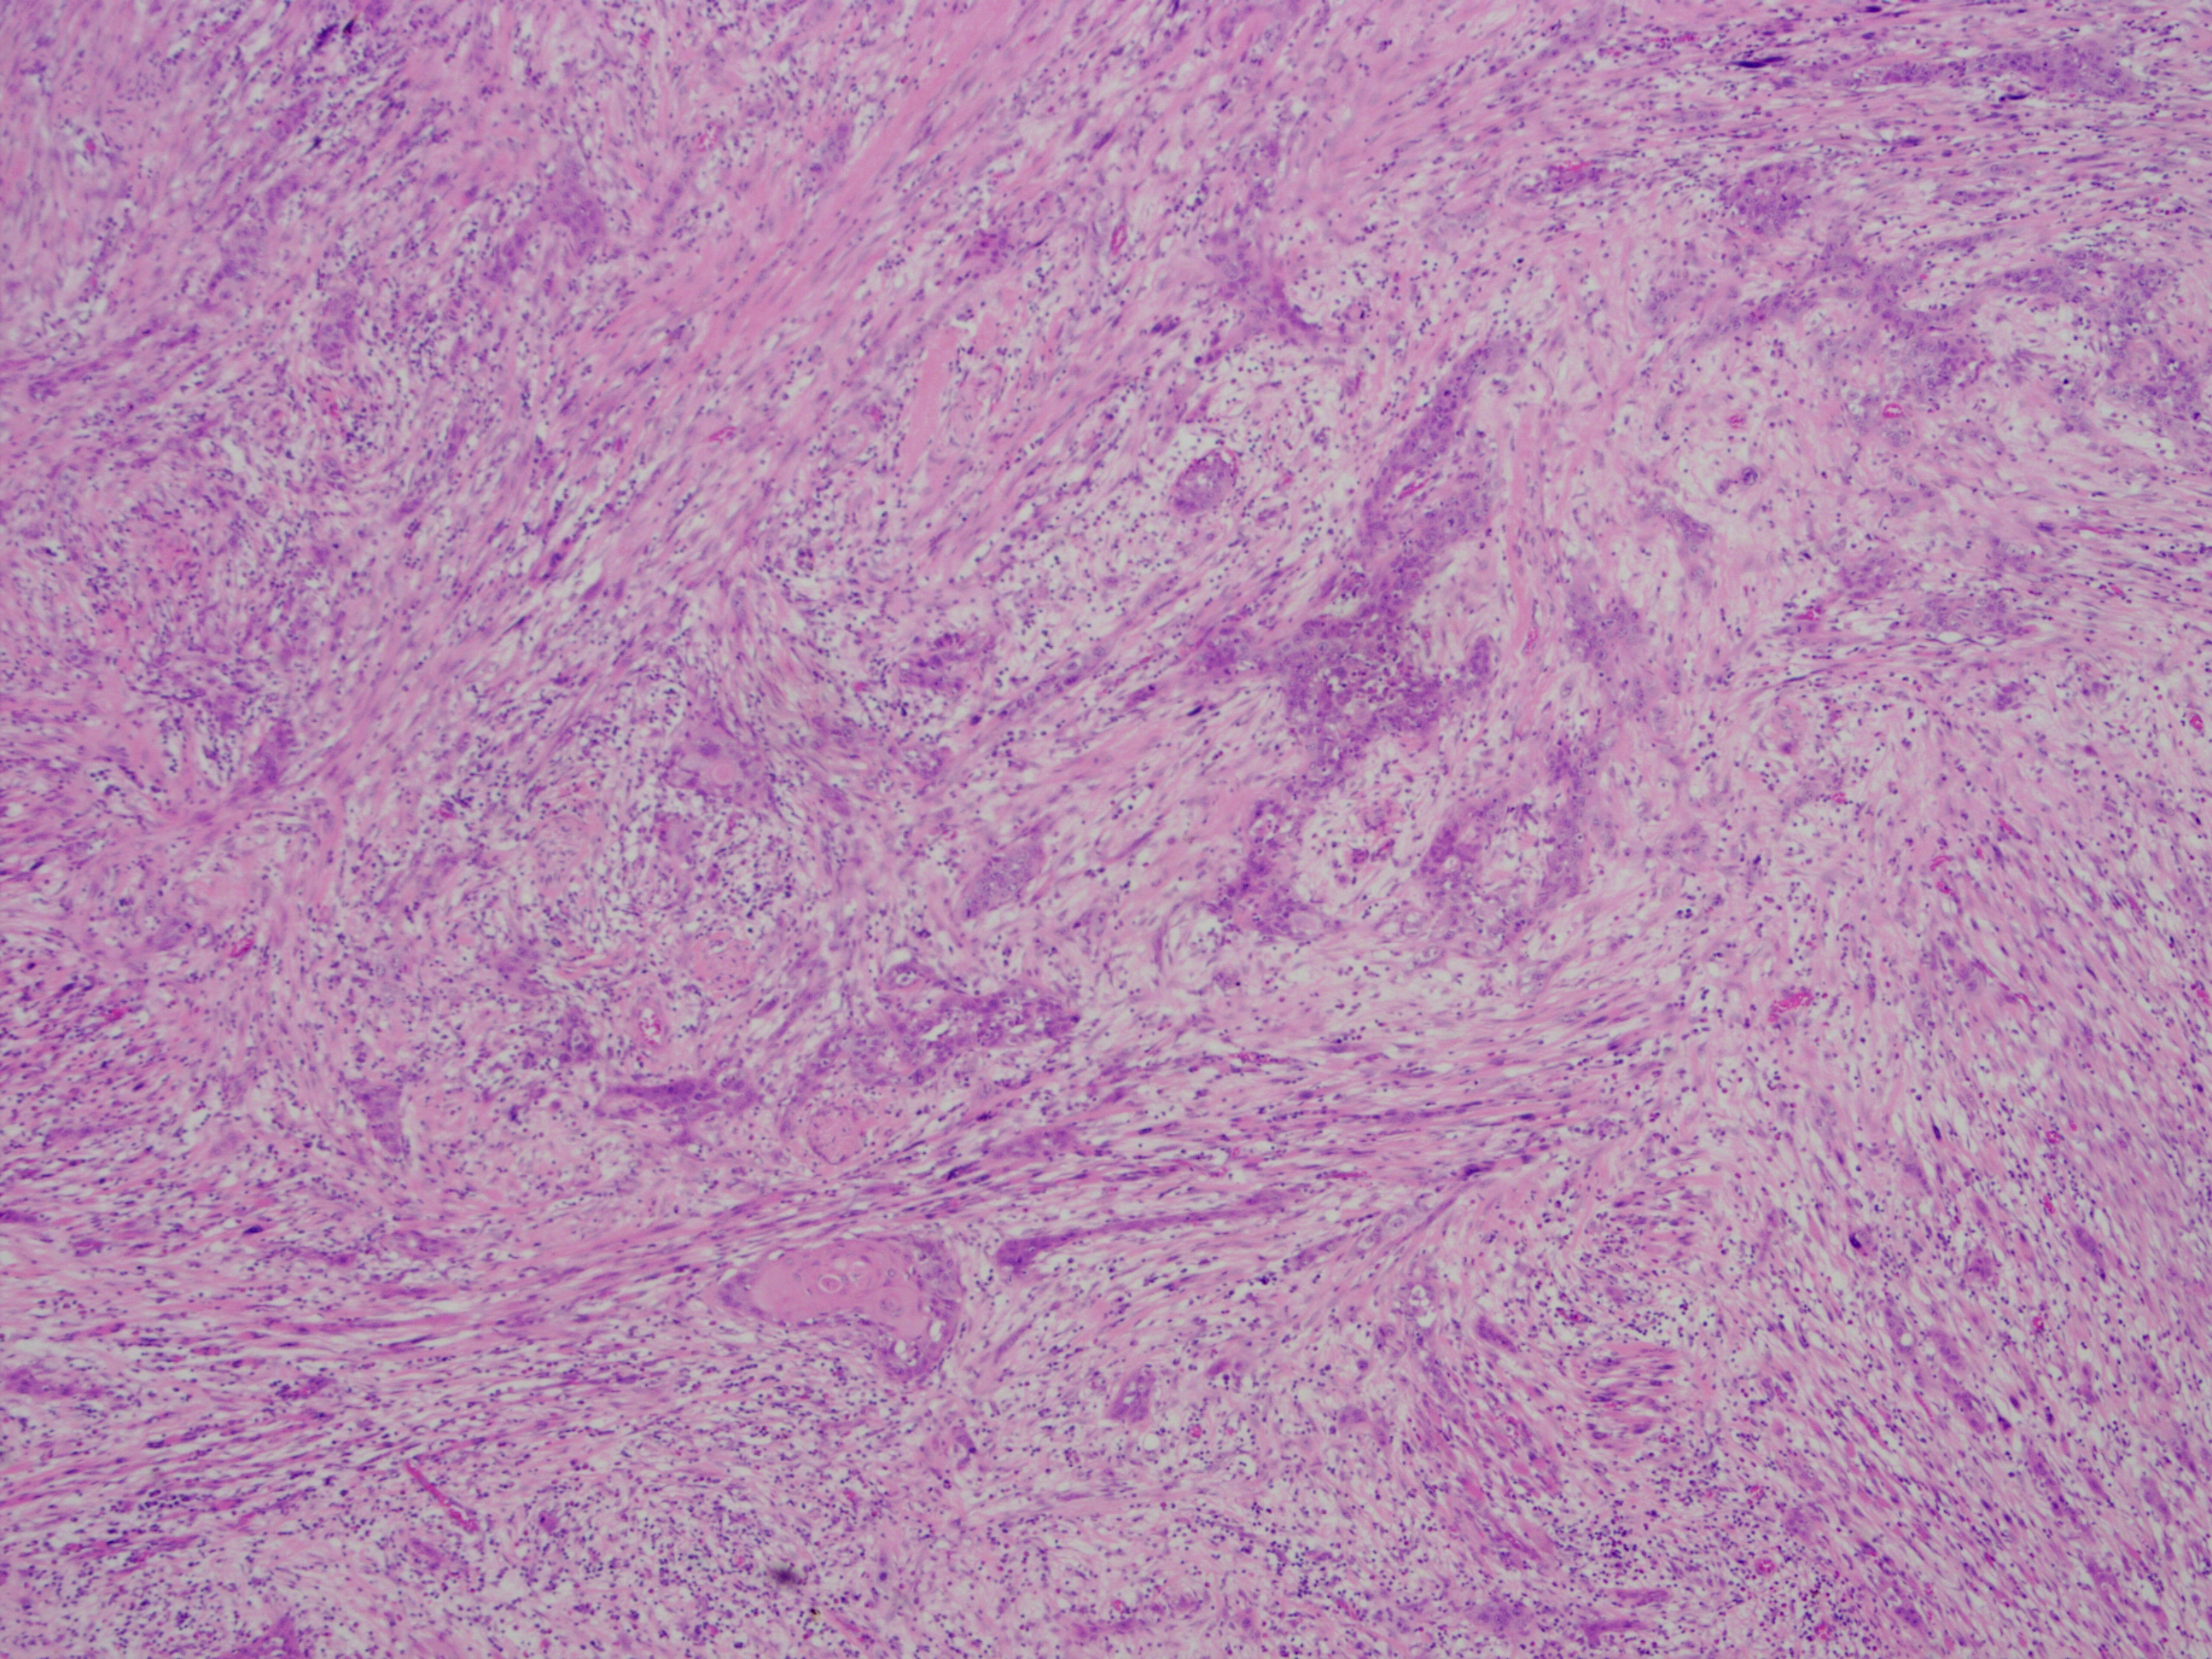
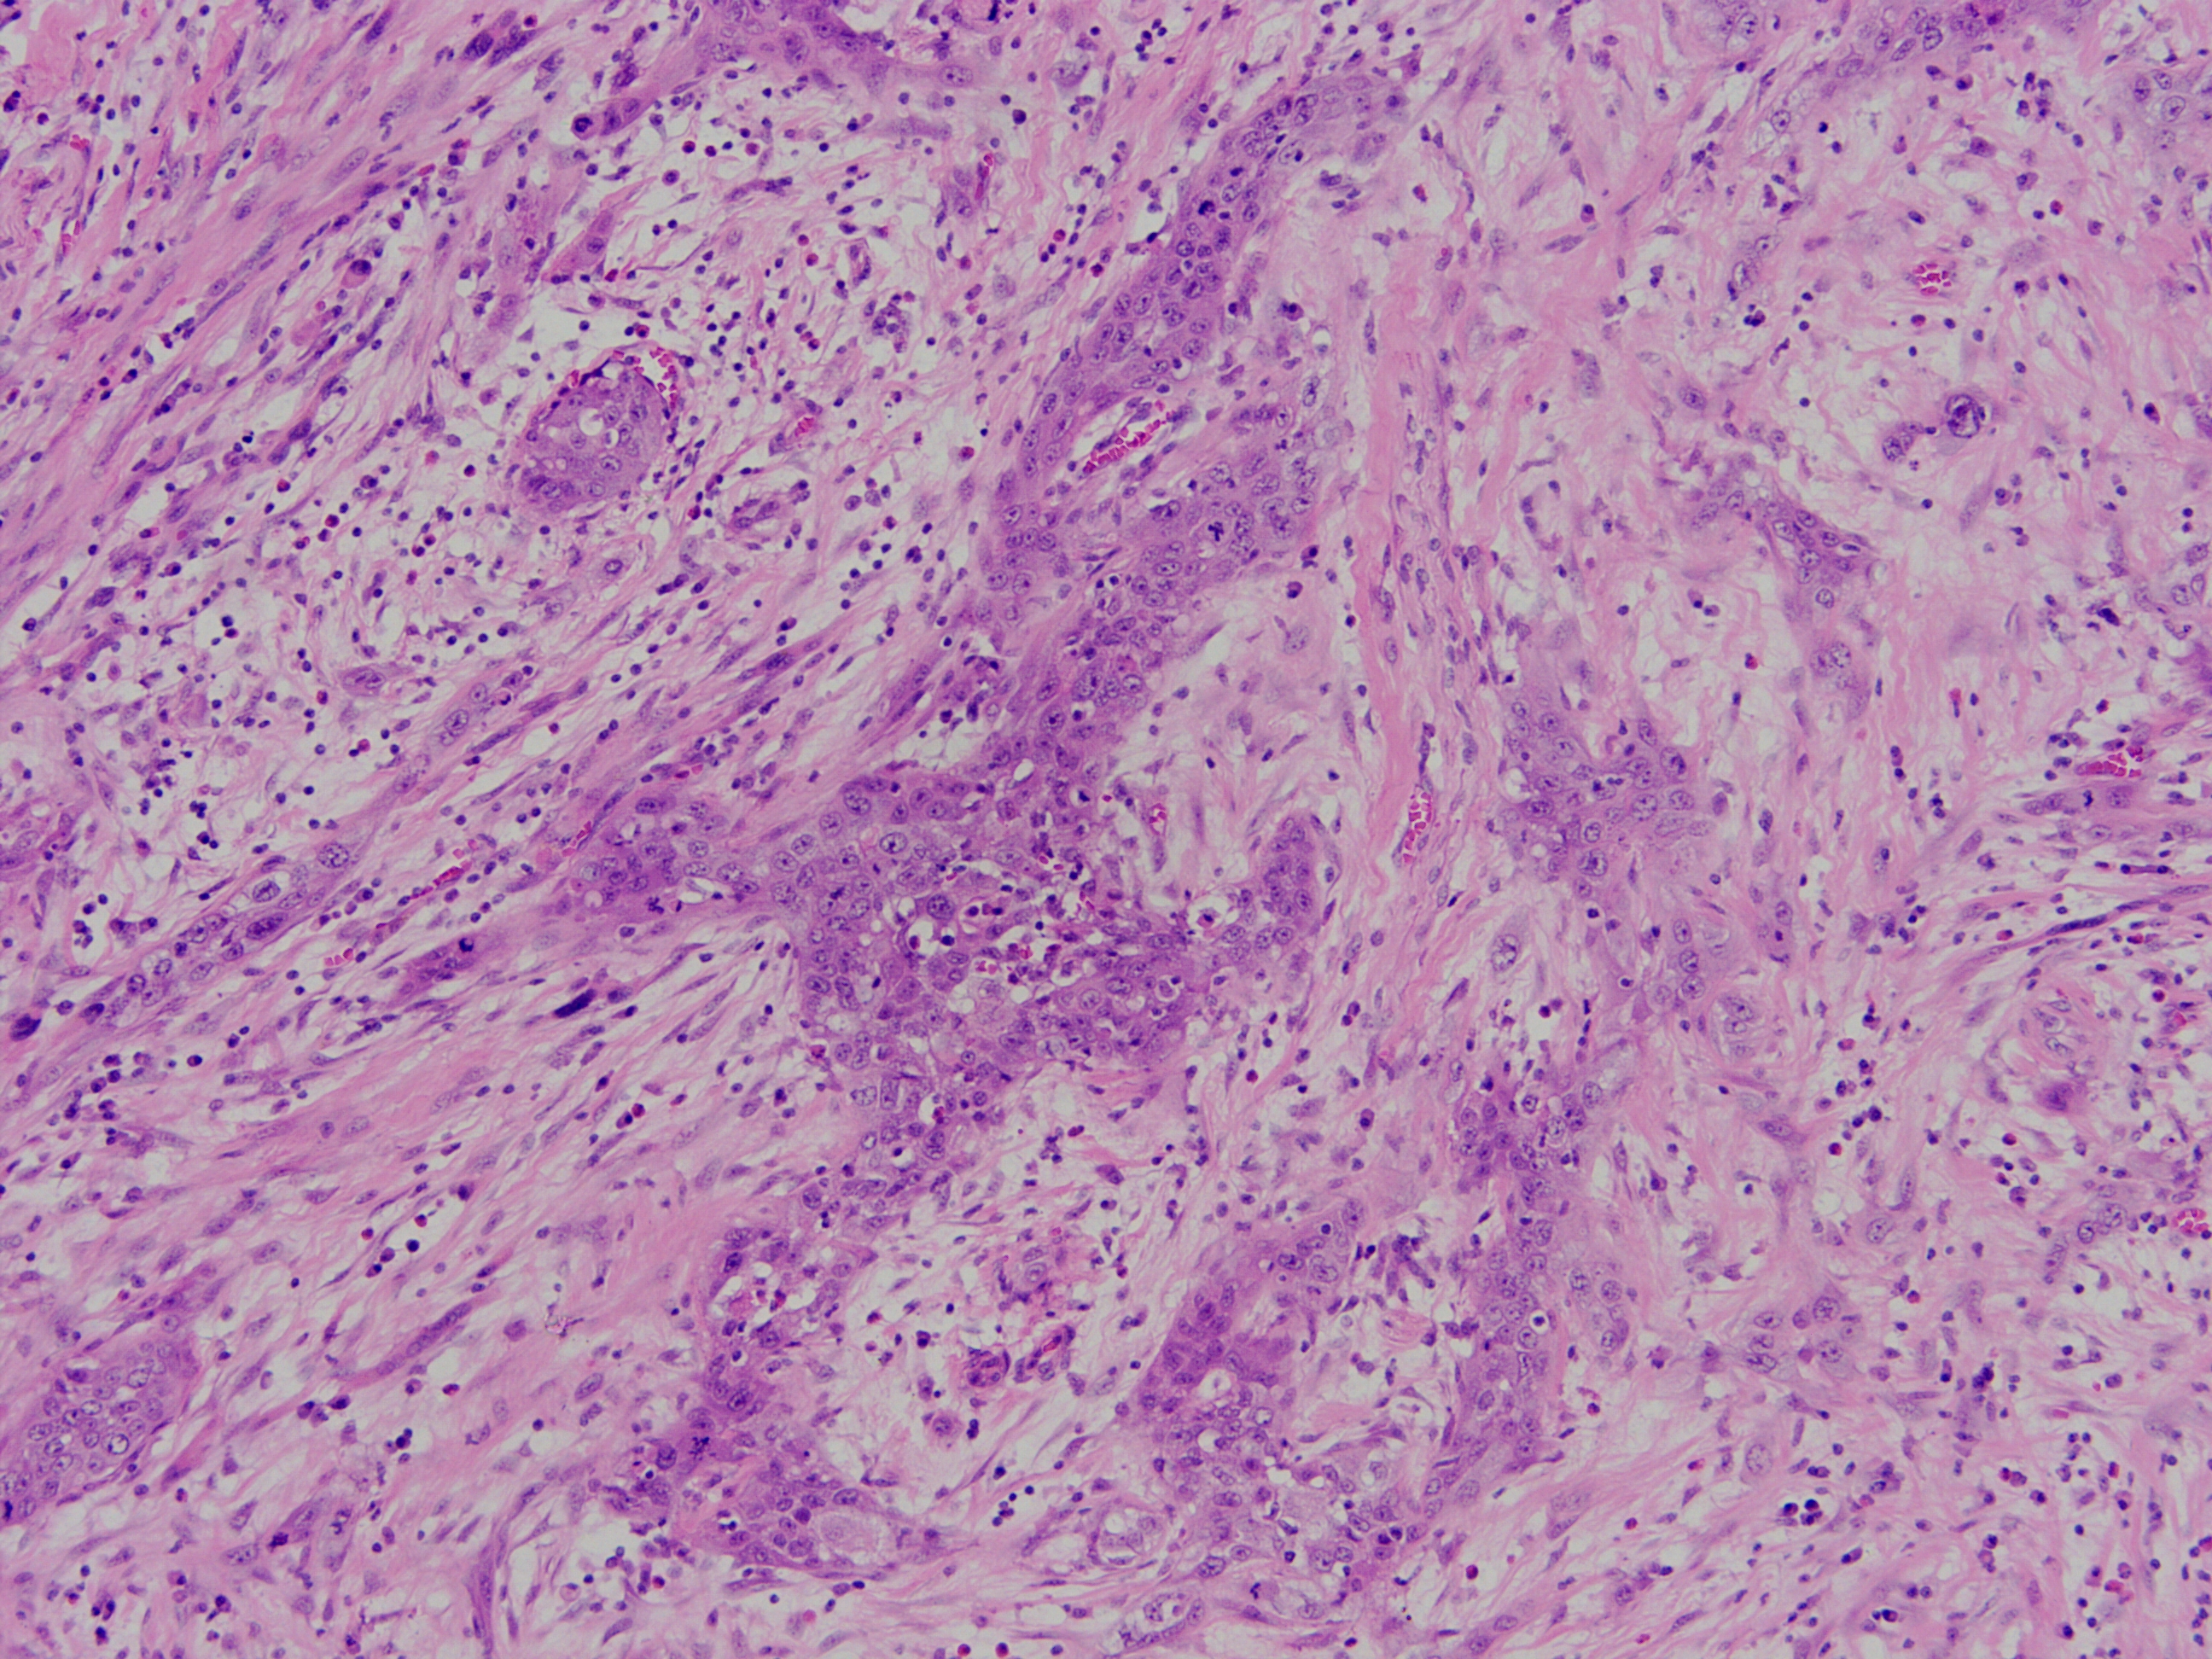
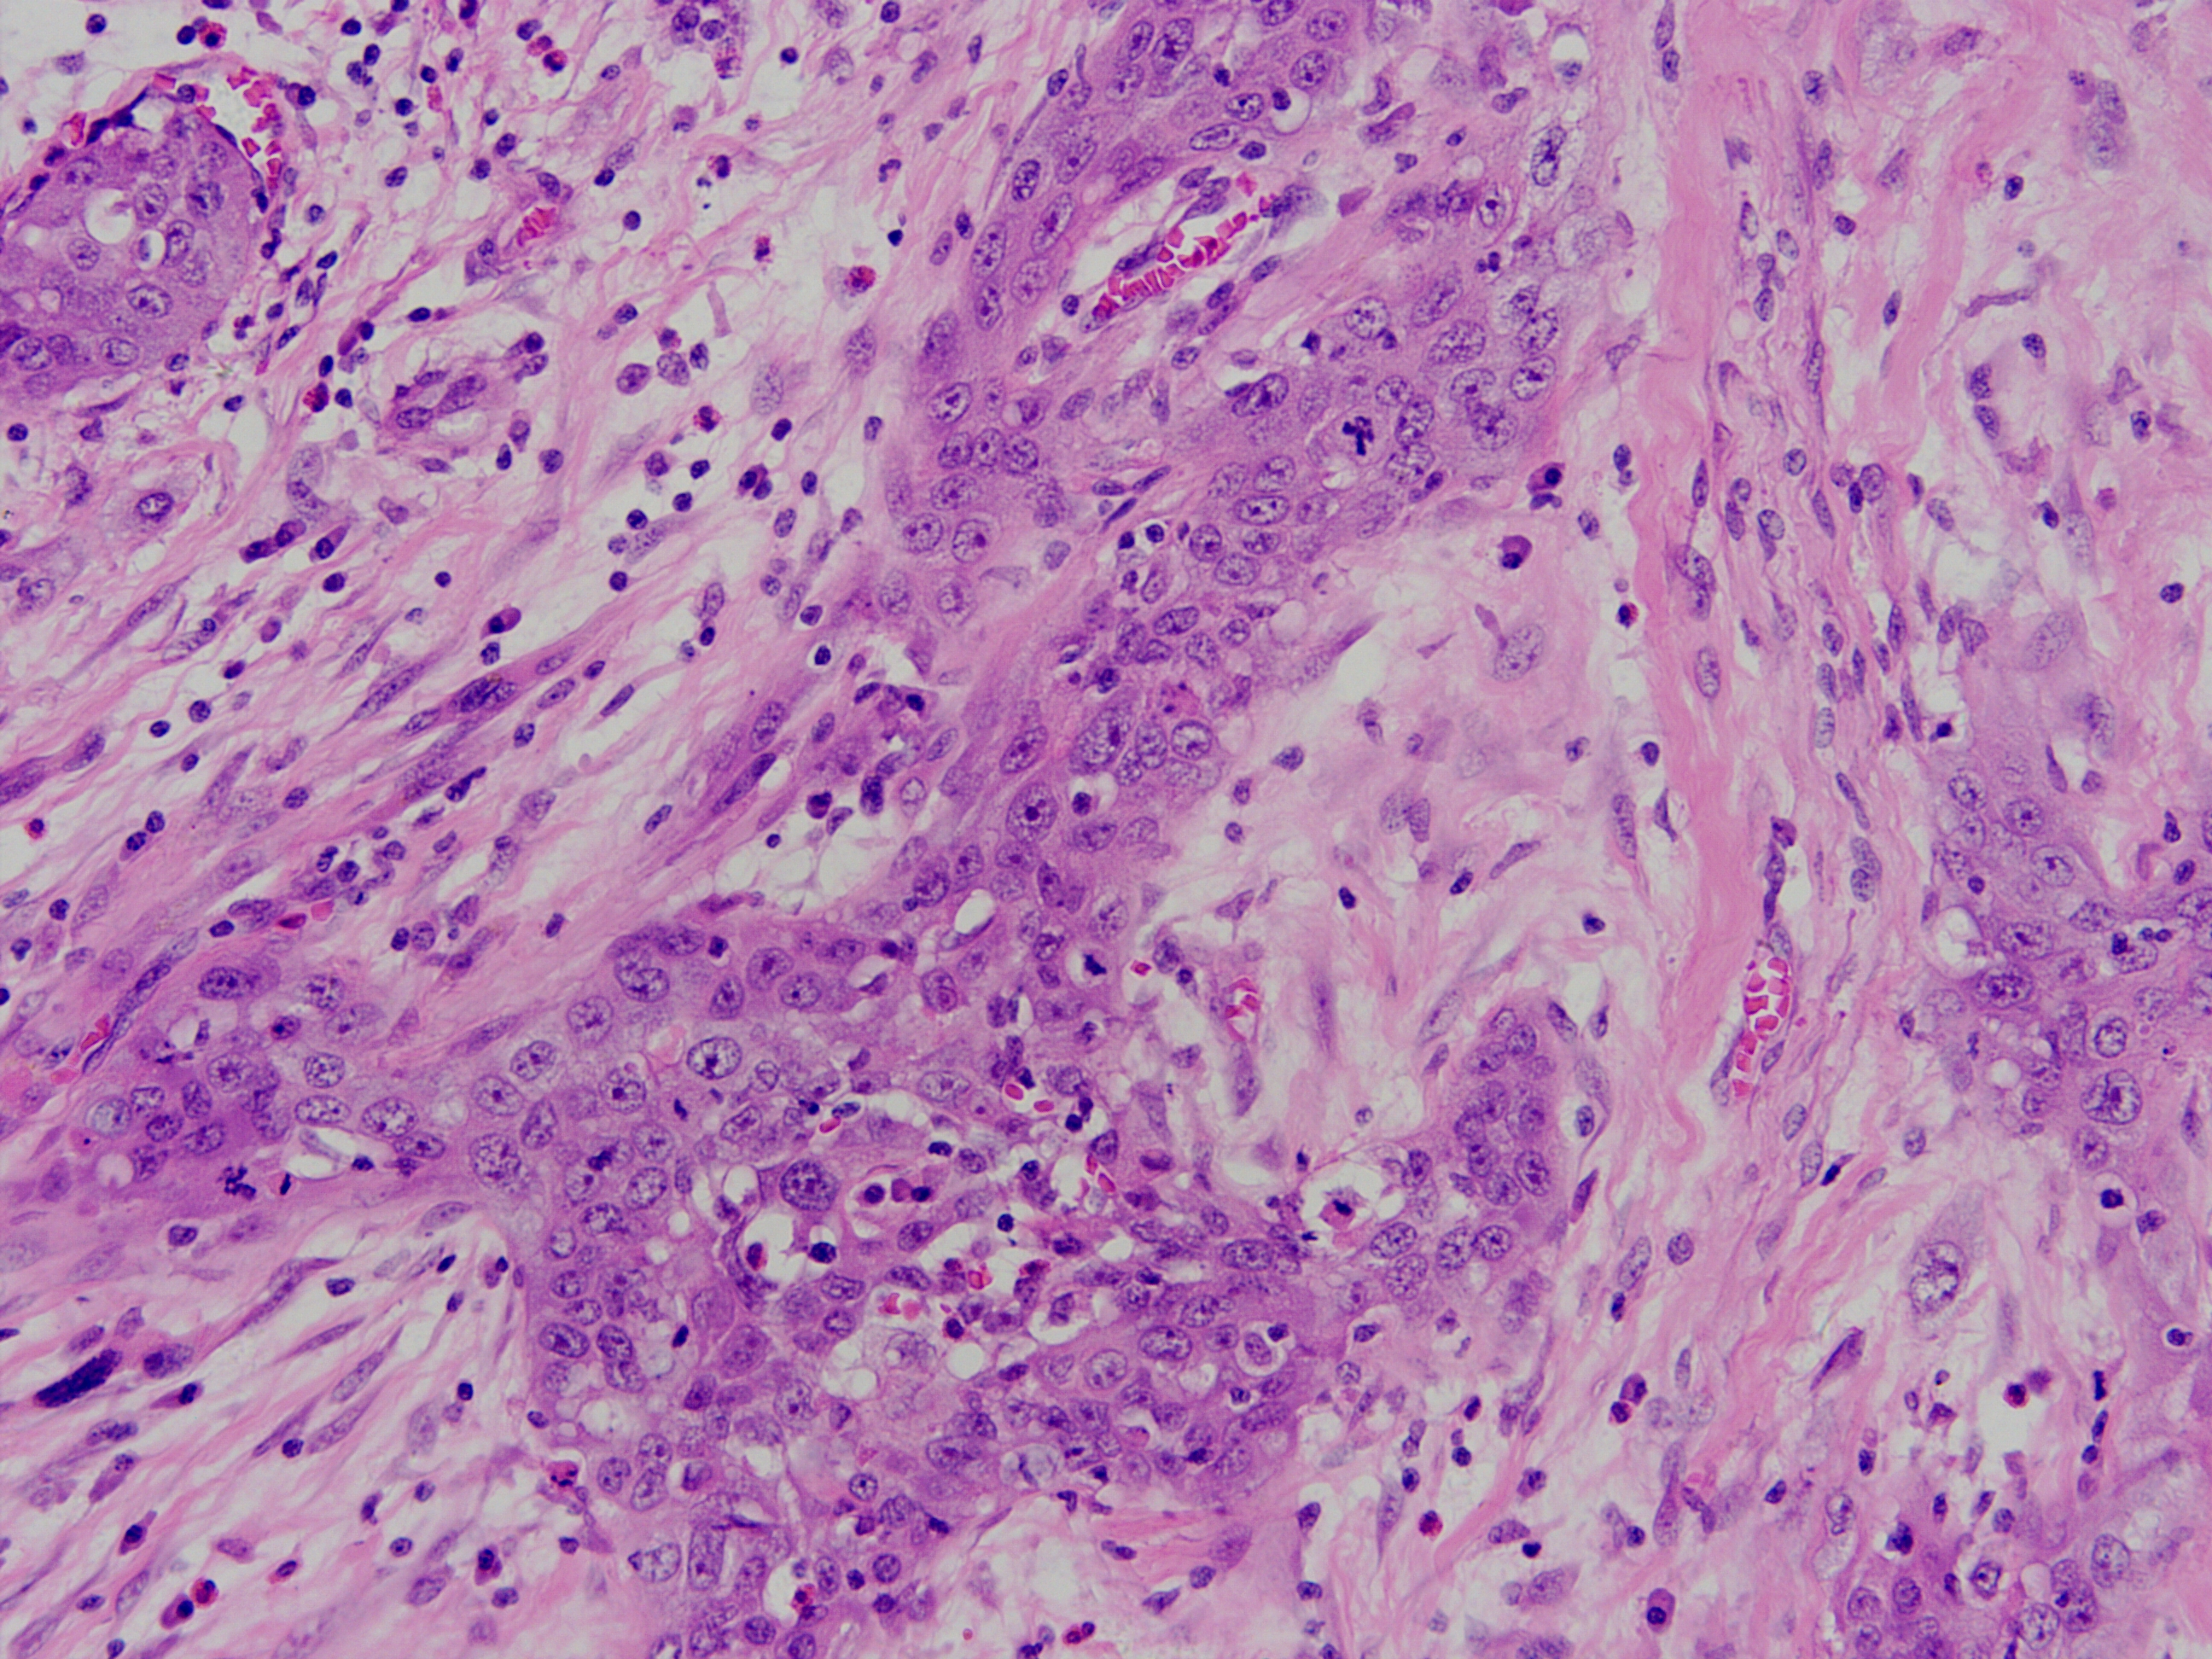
H&E-stained tissue from a patient who had surgery for a lesion of the tongue. The photos show the central part of the tumor at original magnifications of x40, x100 and x200, in that order.
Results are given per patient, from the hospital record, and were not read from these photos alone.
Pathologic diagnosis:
Oral squamous cell carcinoma, moderately differentiated.
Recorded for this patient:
The patient's record lists perineural invasion. The record does not list intravascular tumor emboli or regional lymph node metastasis. The record gives the surgical margin as clear of tumor.